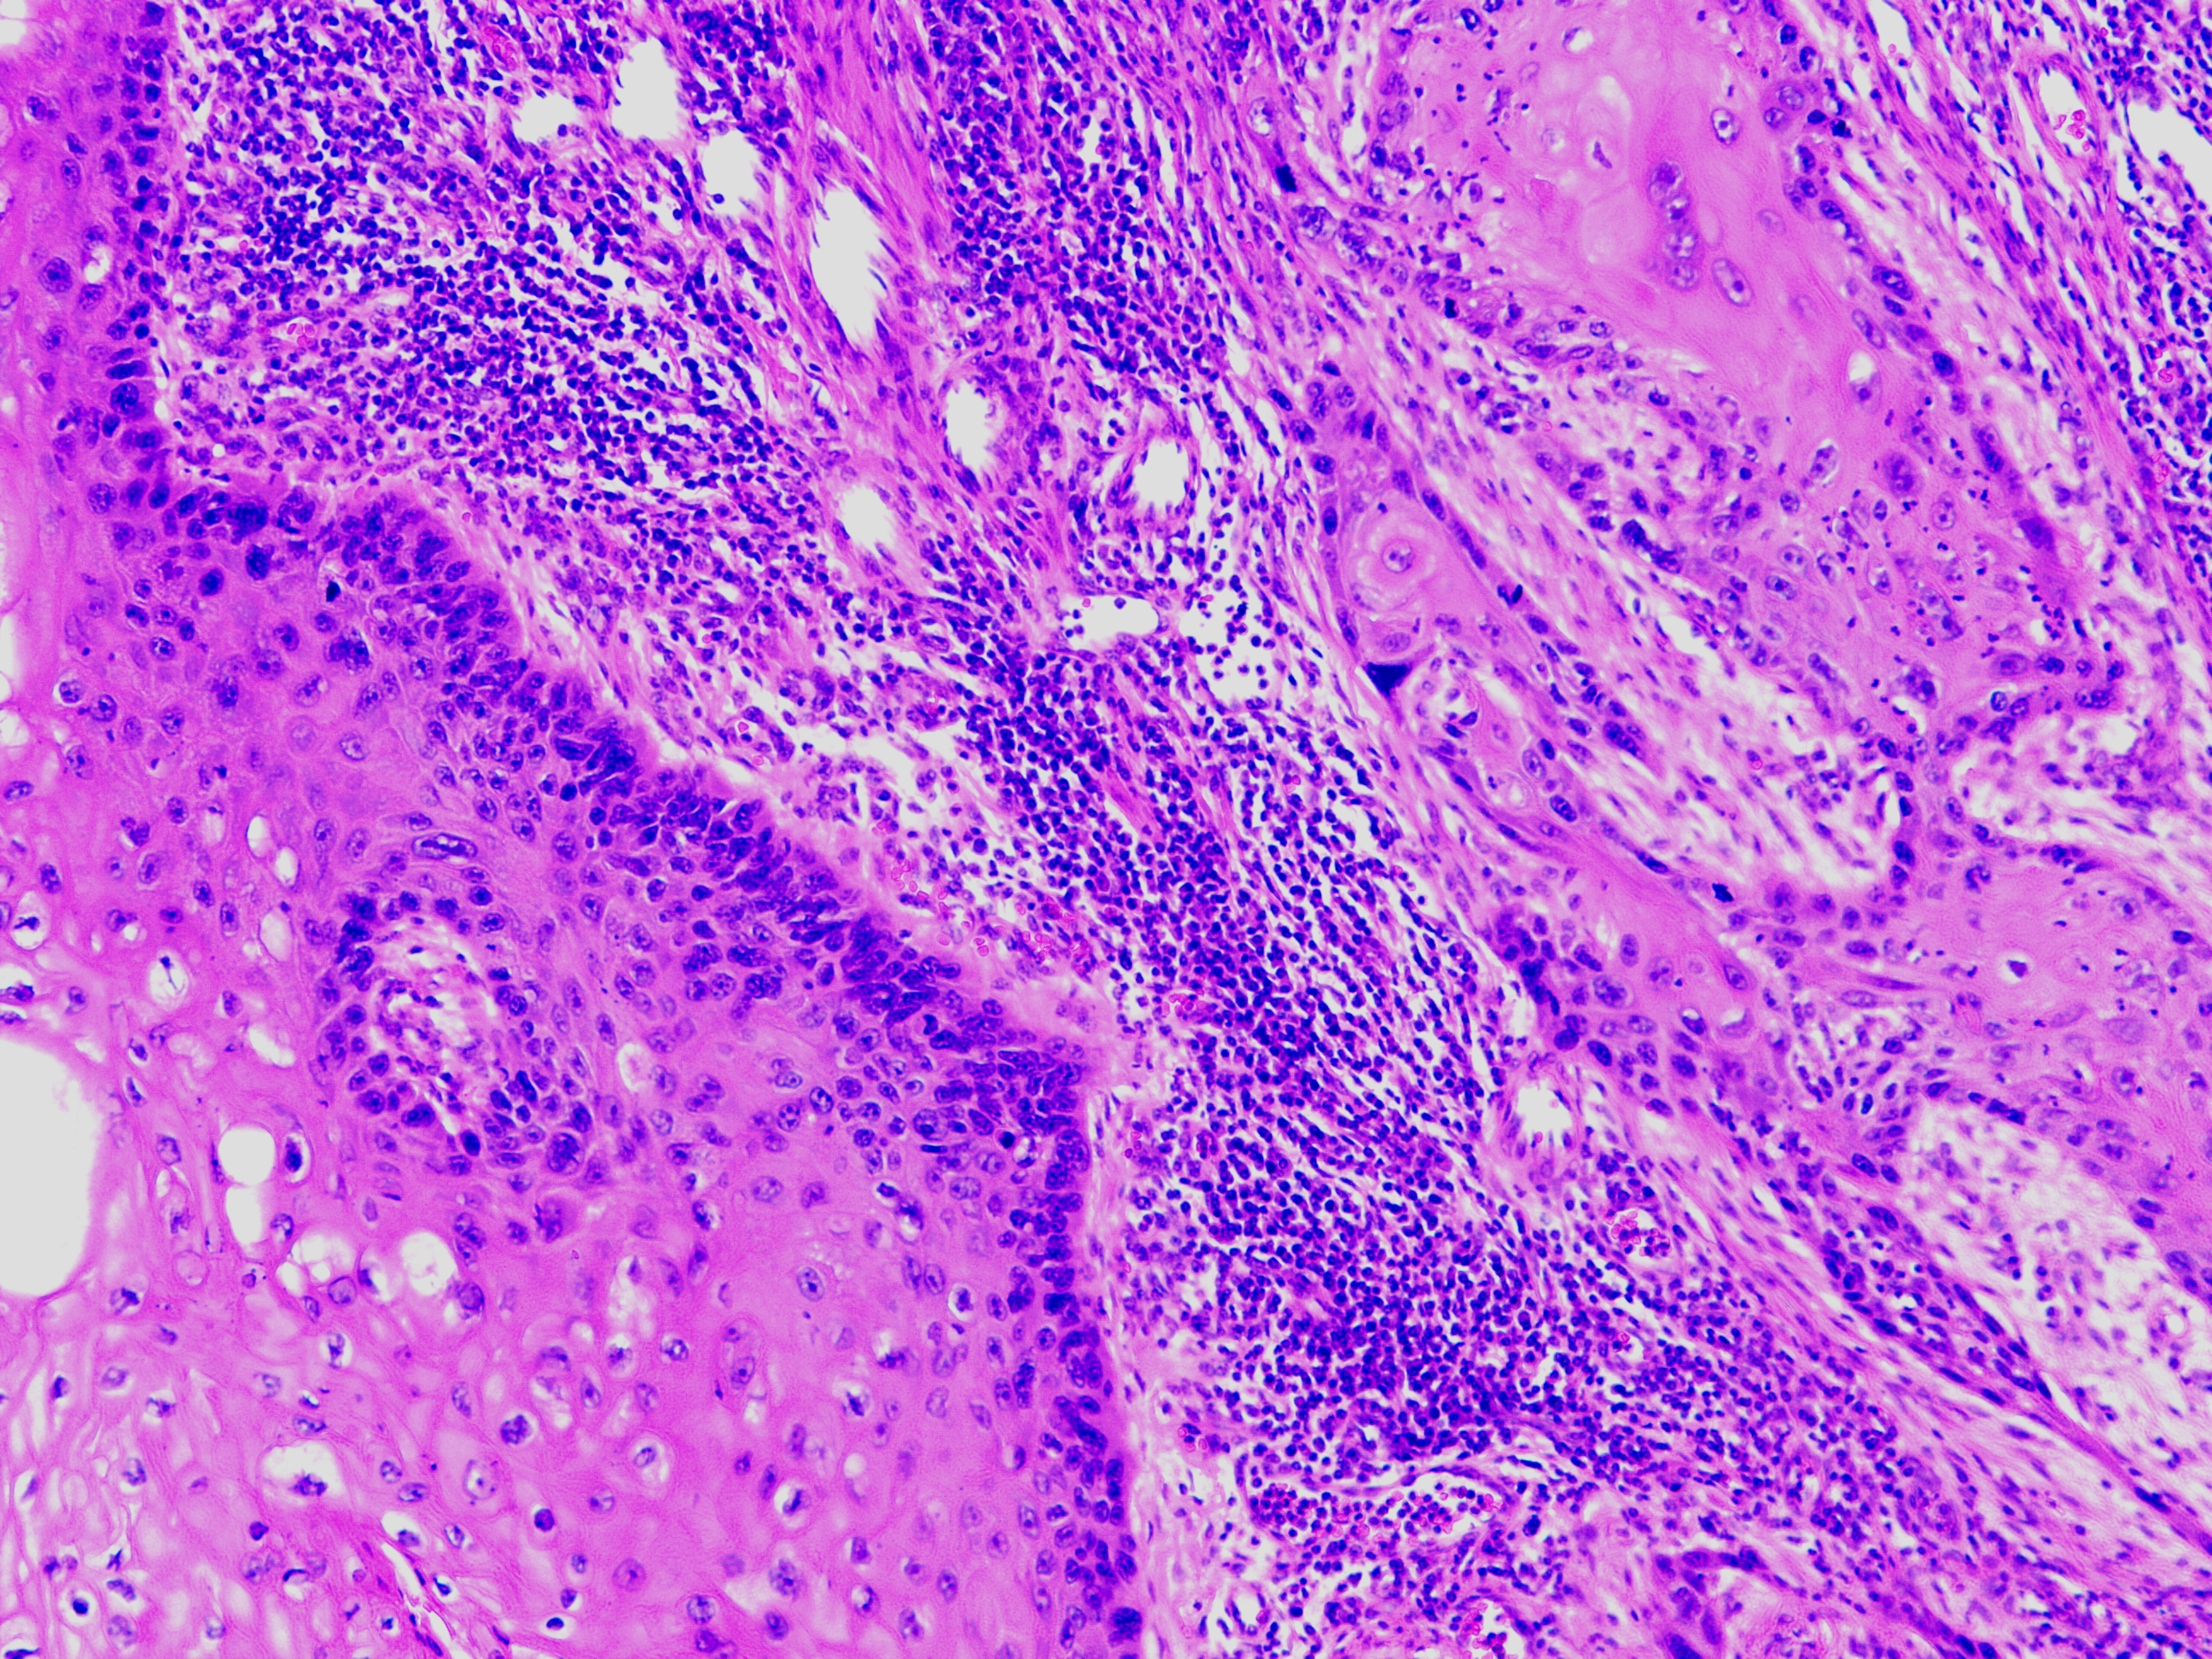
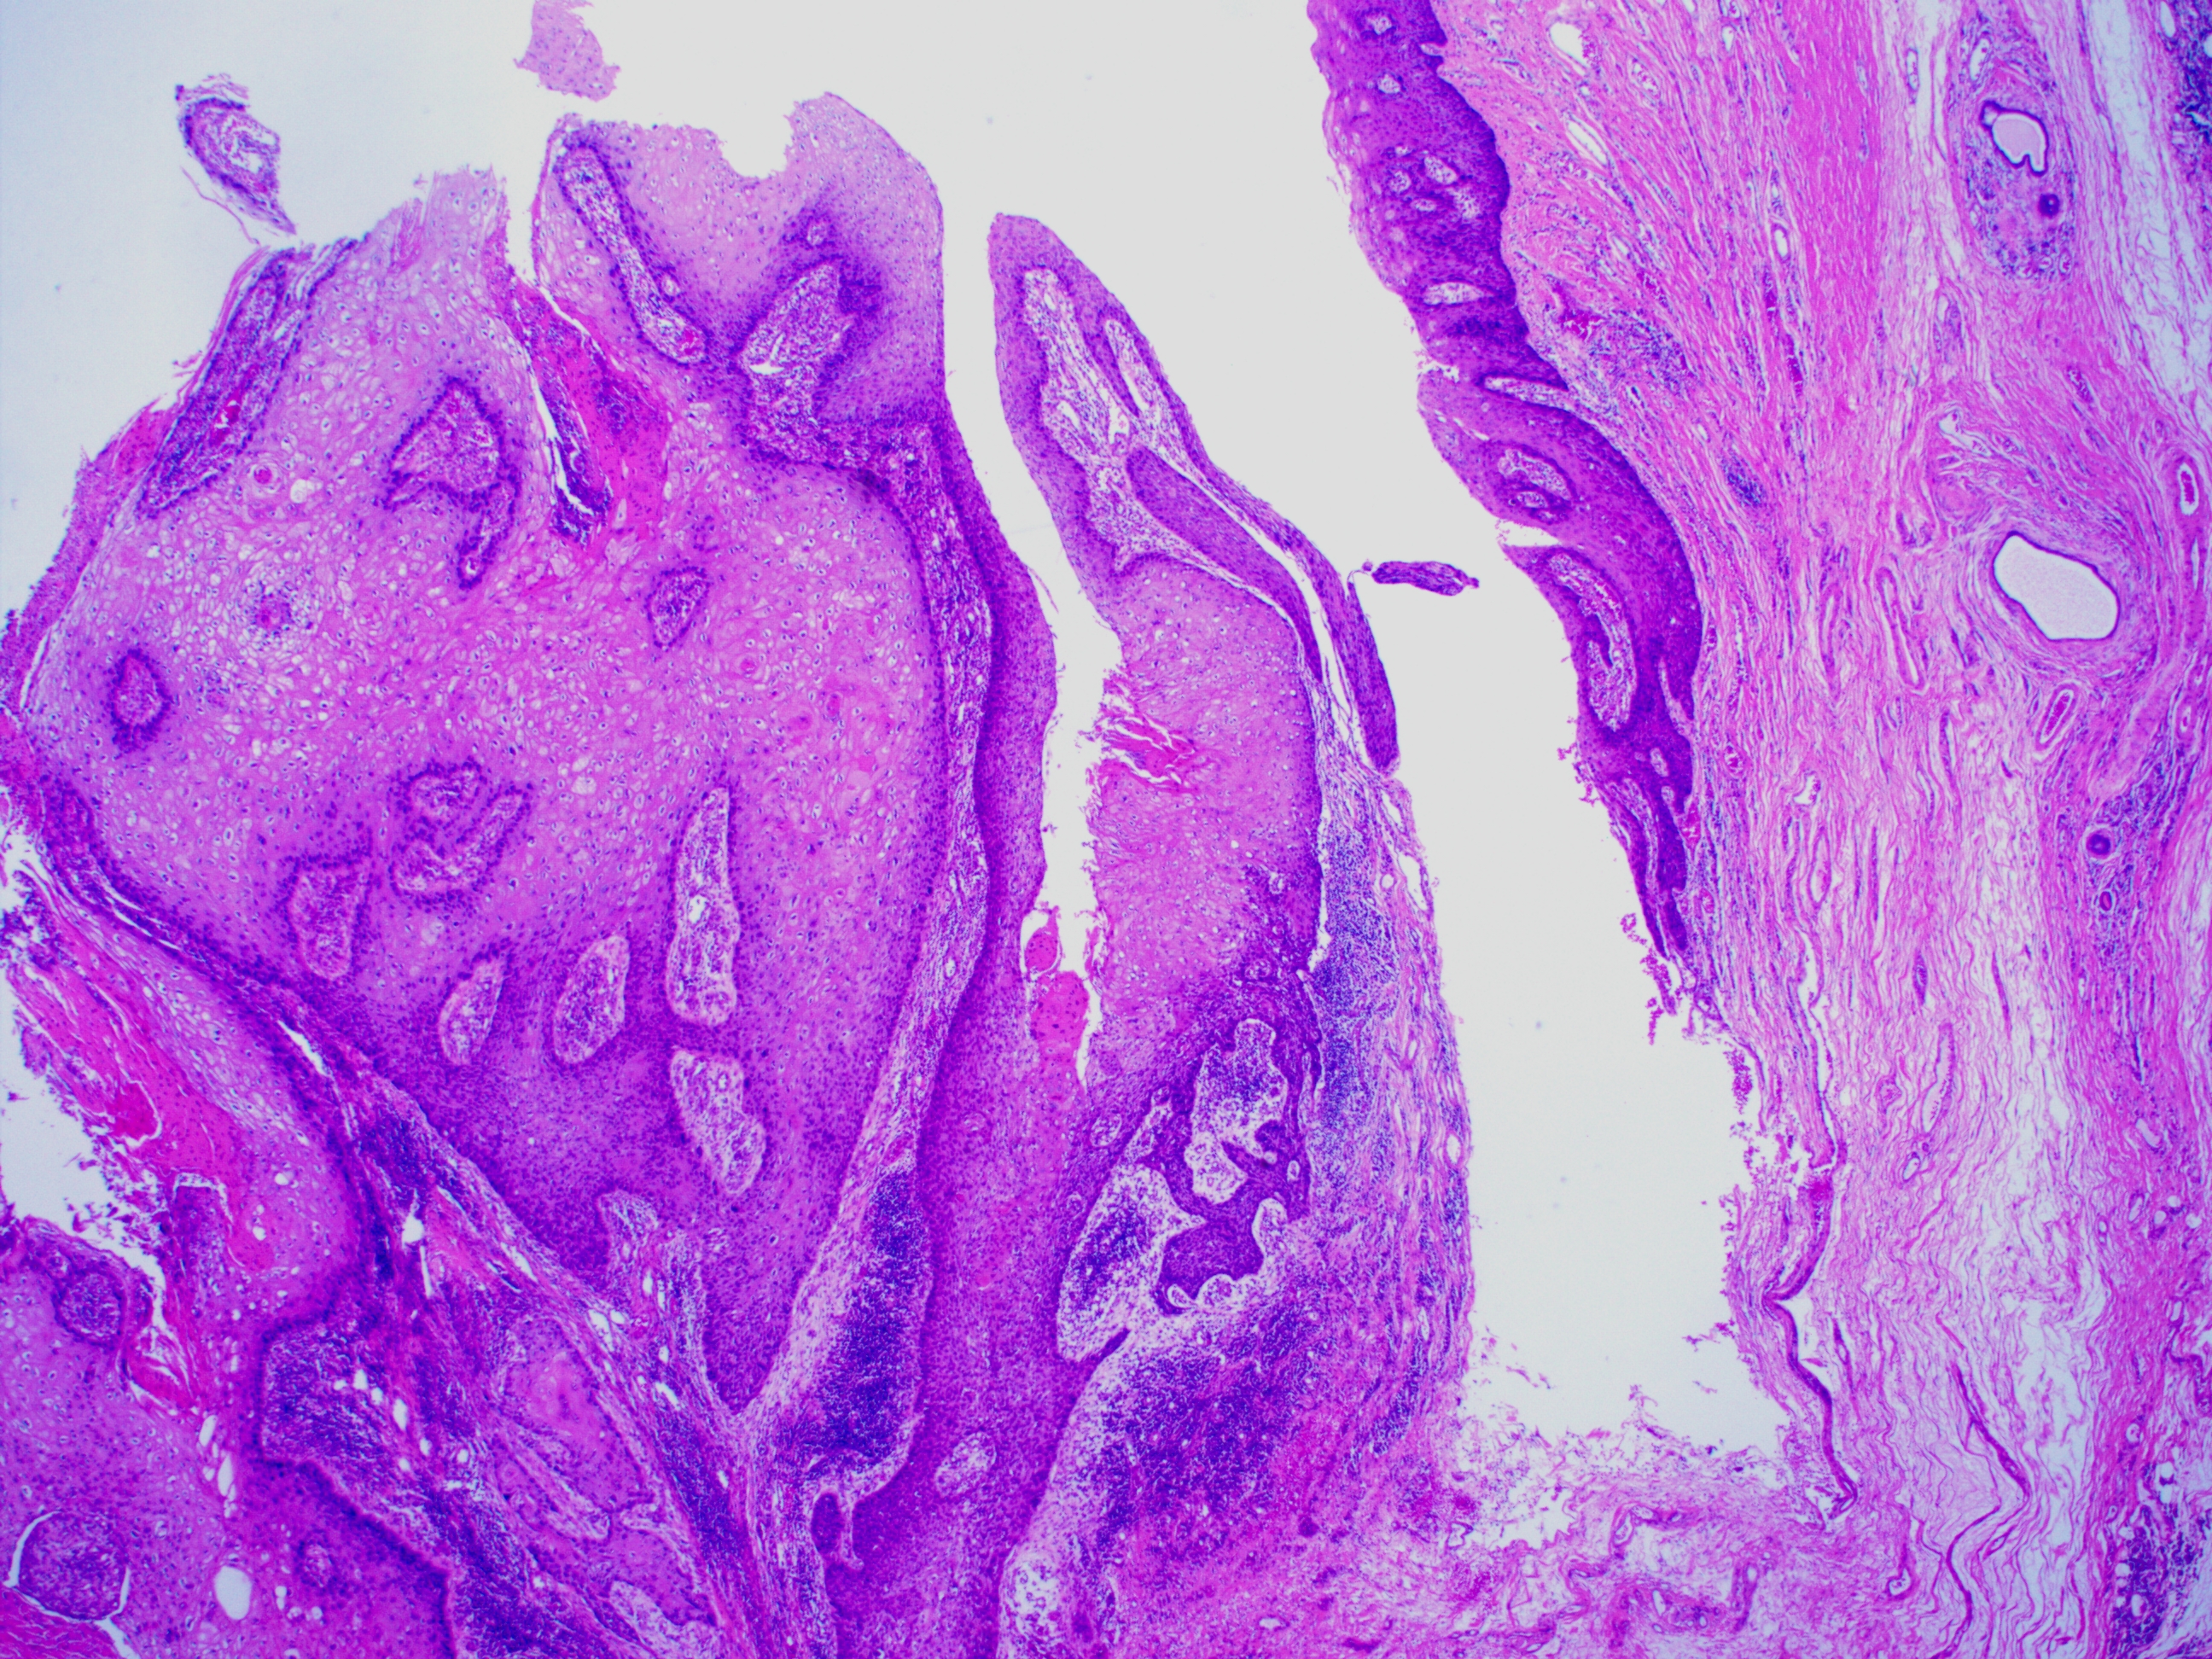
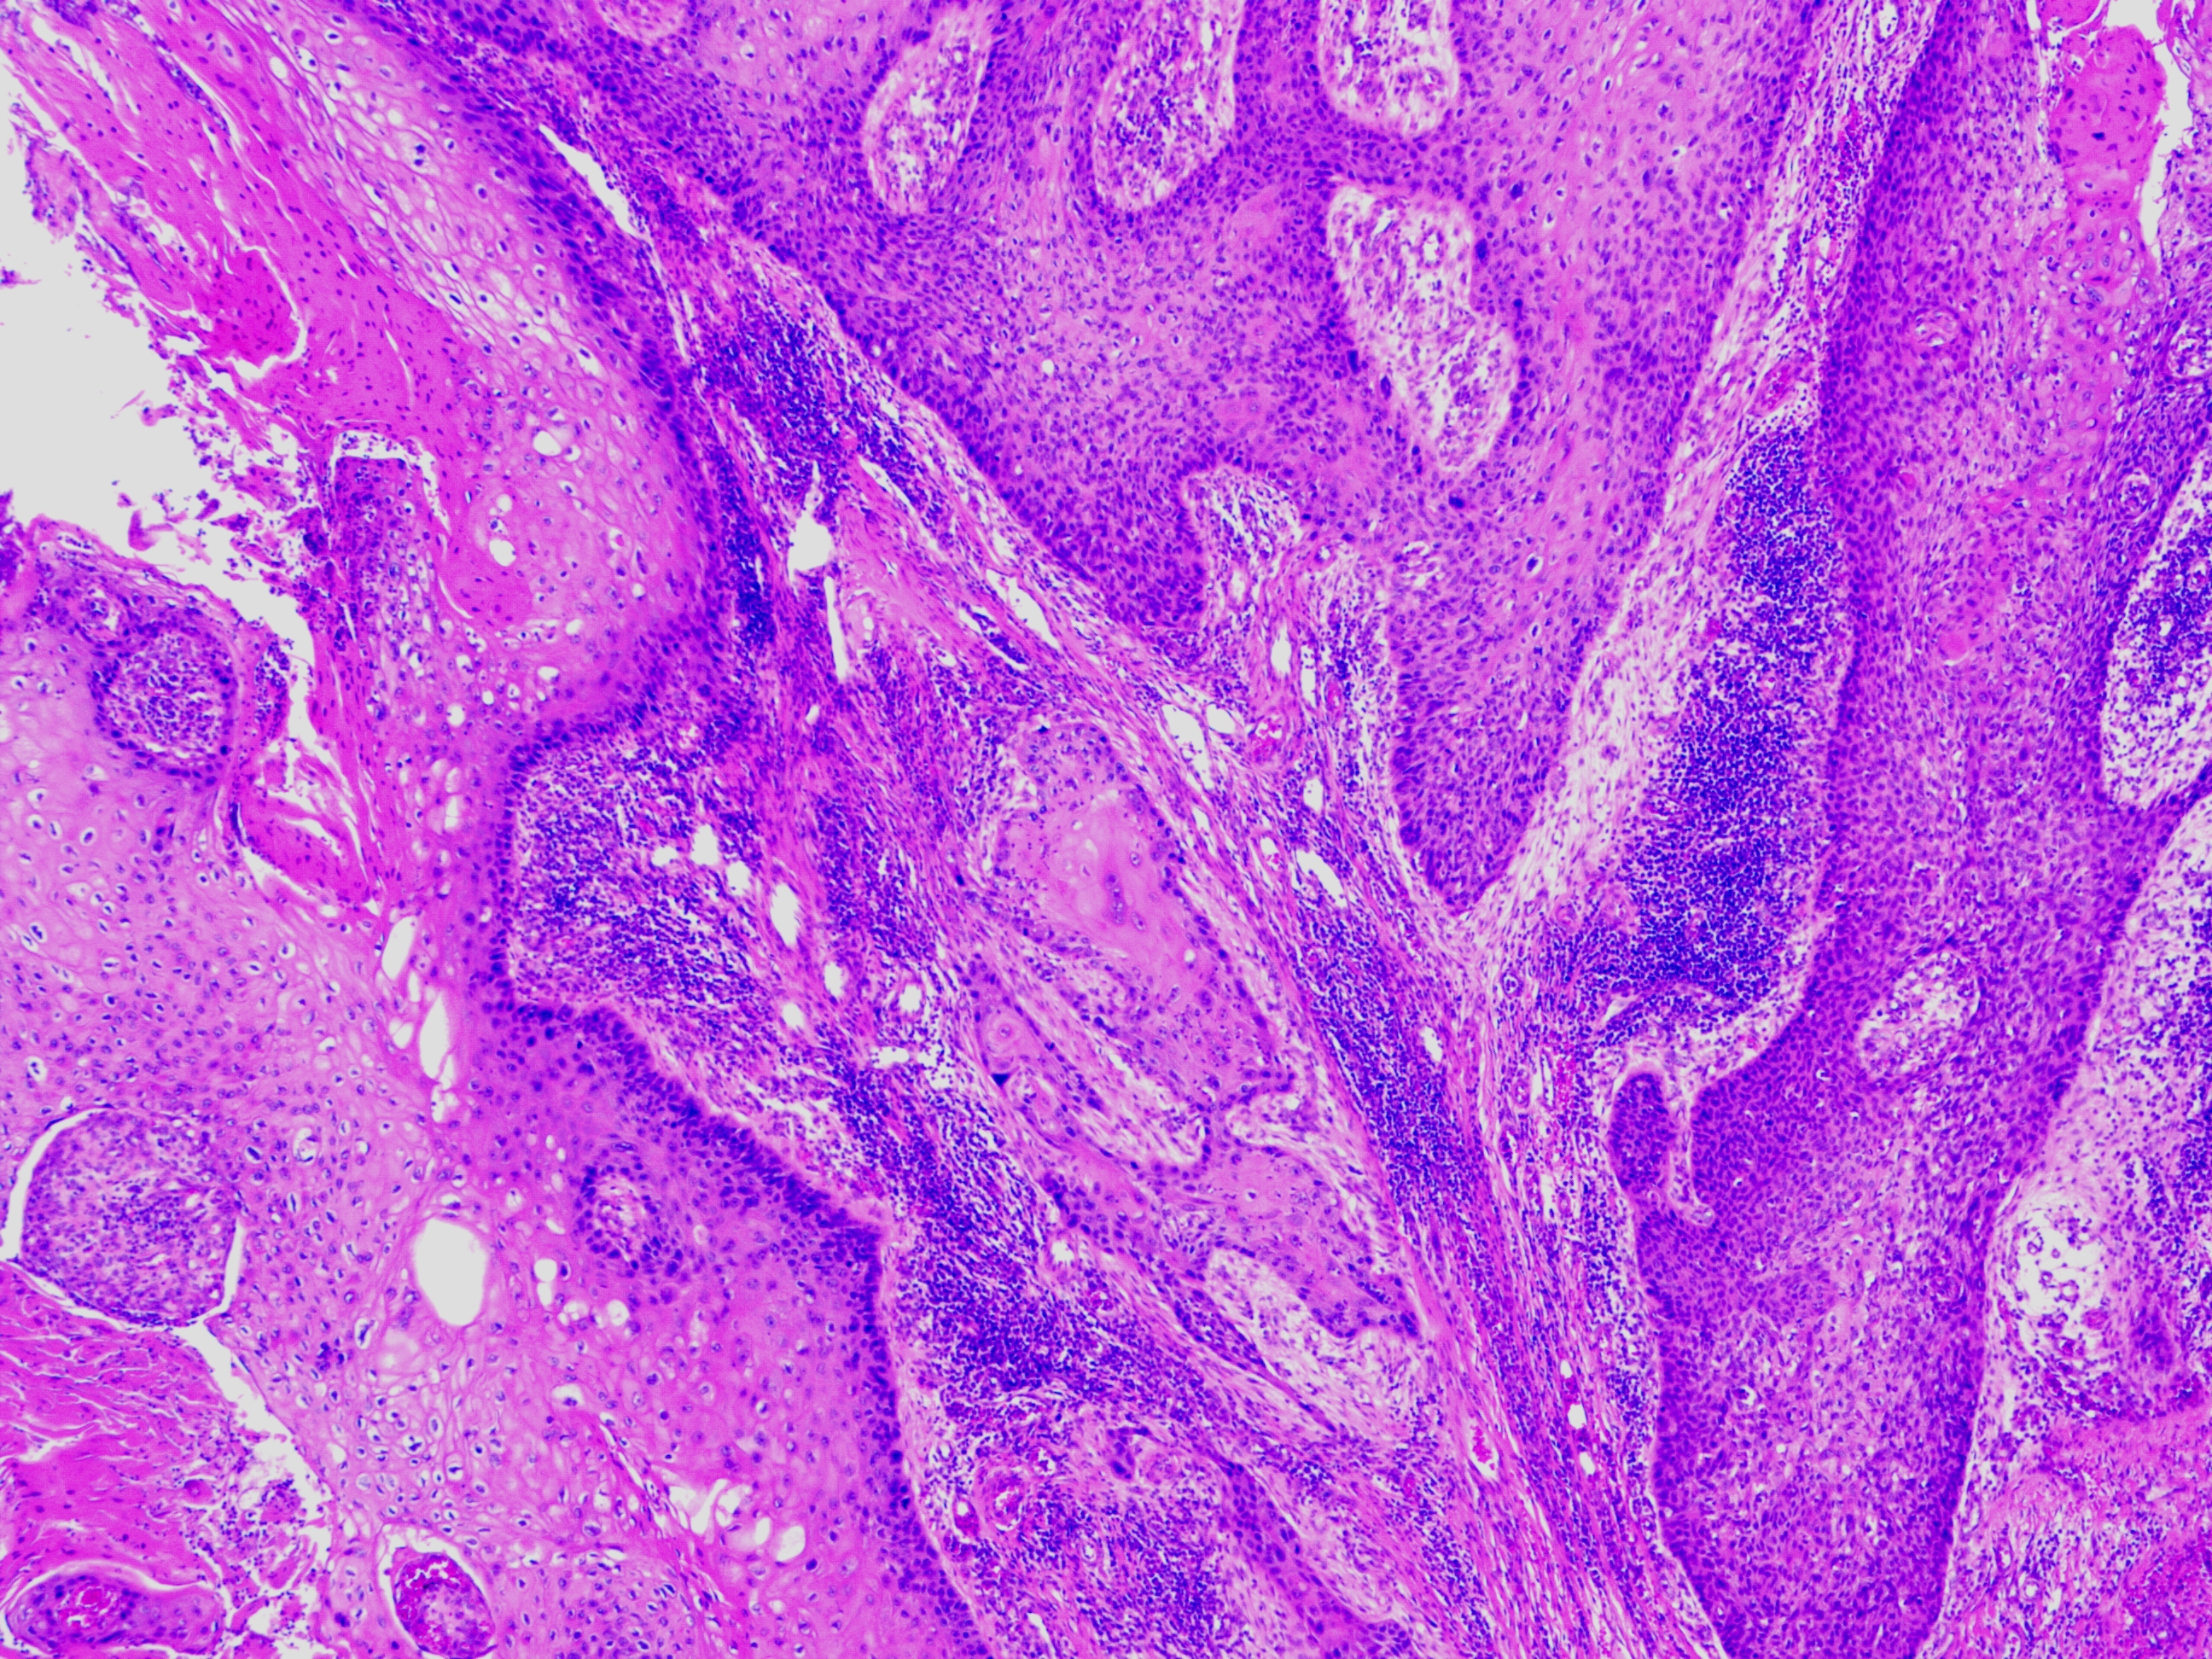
H&E-stained tissue from a patient who had surgery for a lesion of the tongue. The photos show the lesion with objectives of 10×, 2× and 4×, in that order.
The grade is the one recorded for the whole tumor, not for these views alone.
{"diagnosis": "squamous cell carcinoma", "differentiation": "moderately differentiated"}